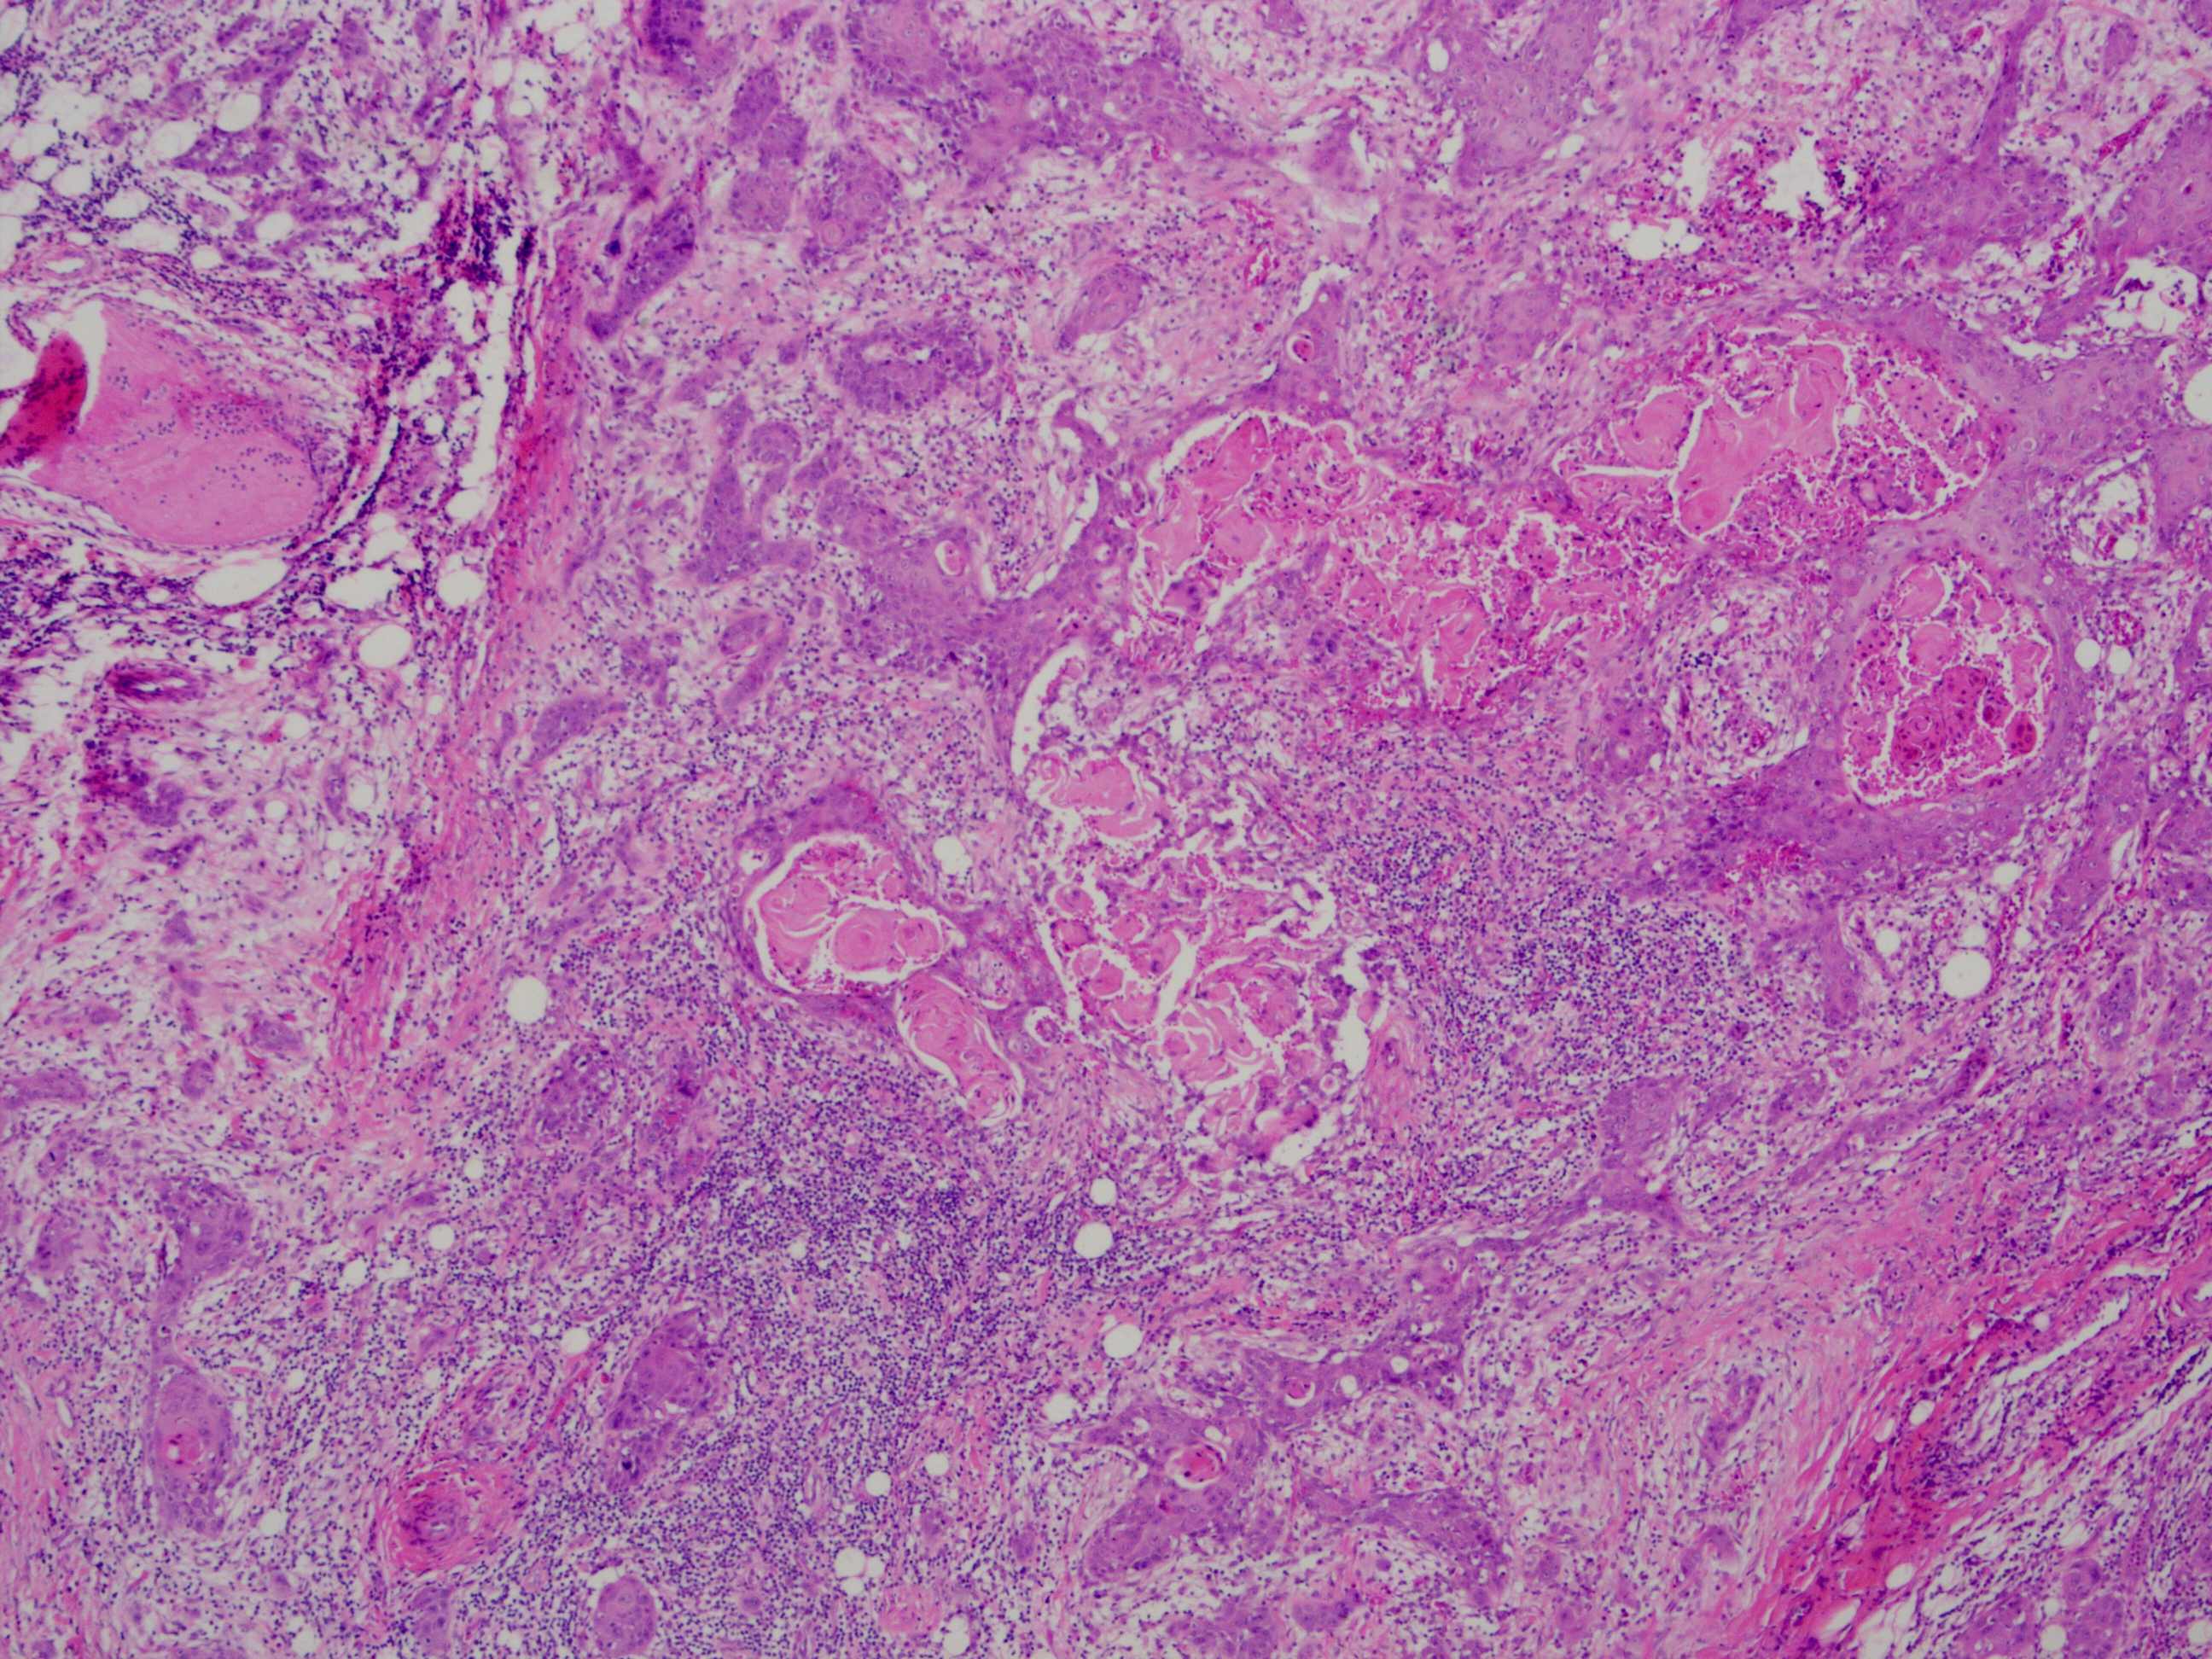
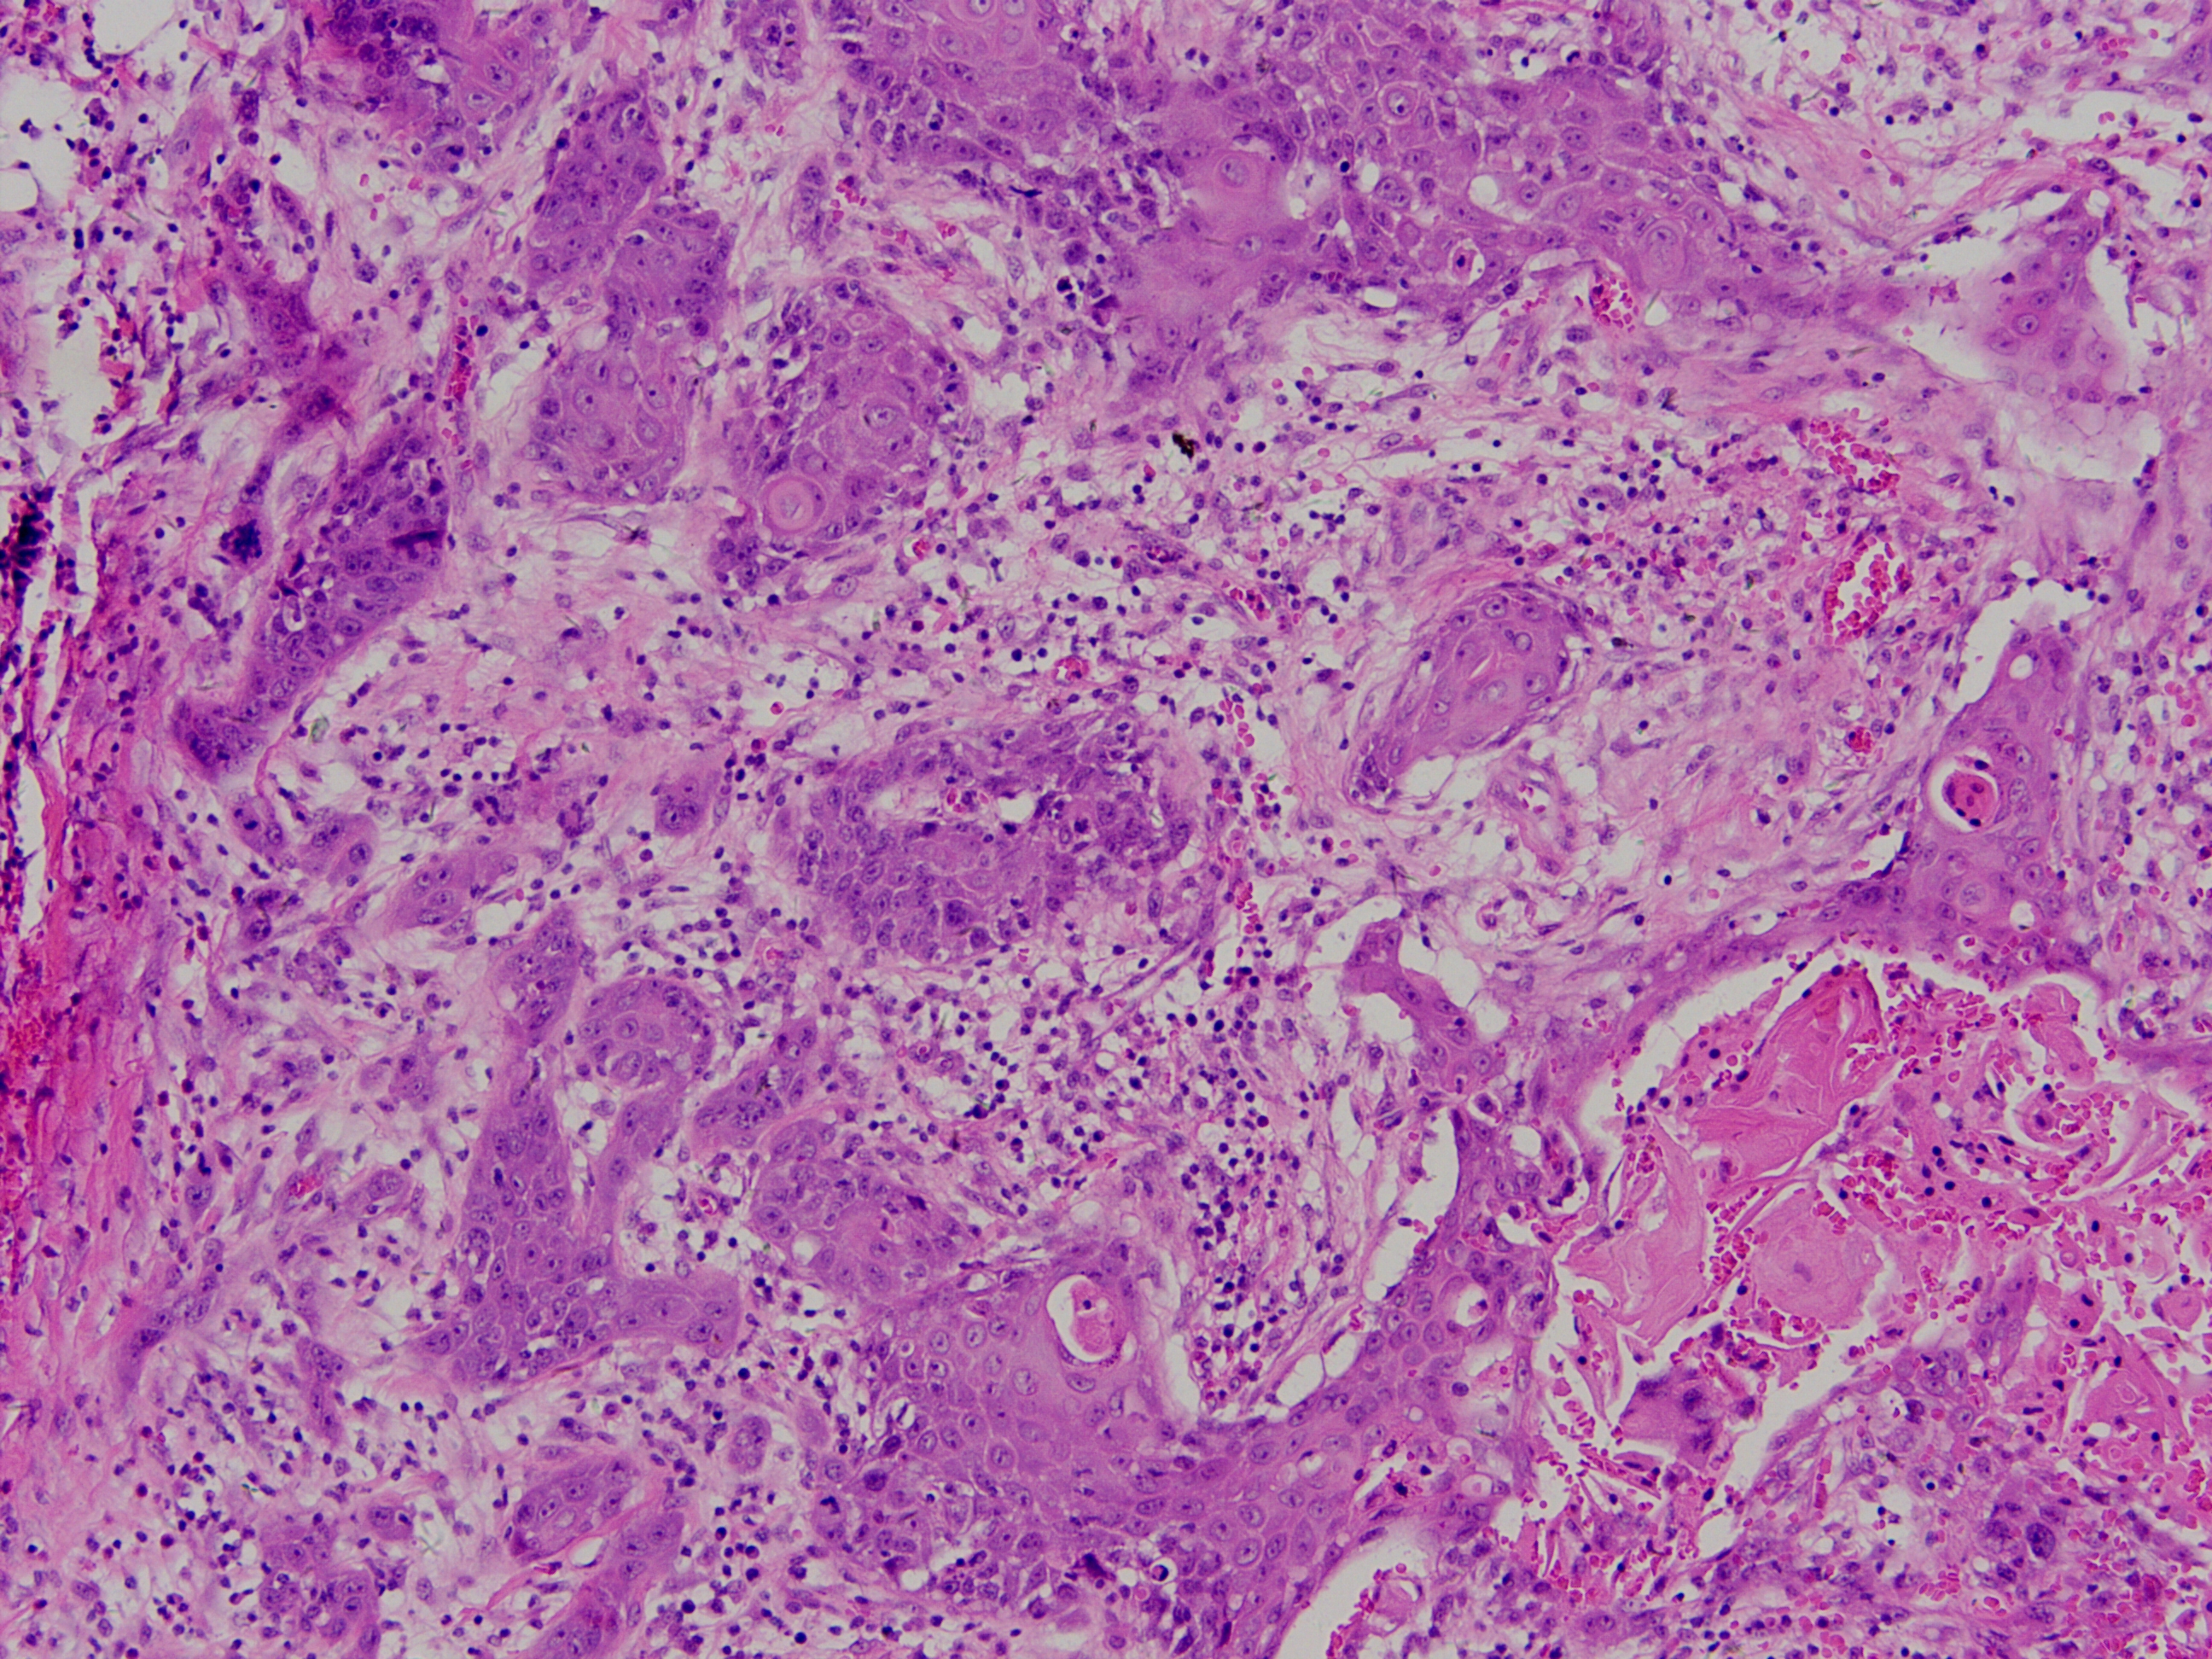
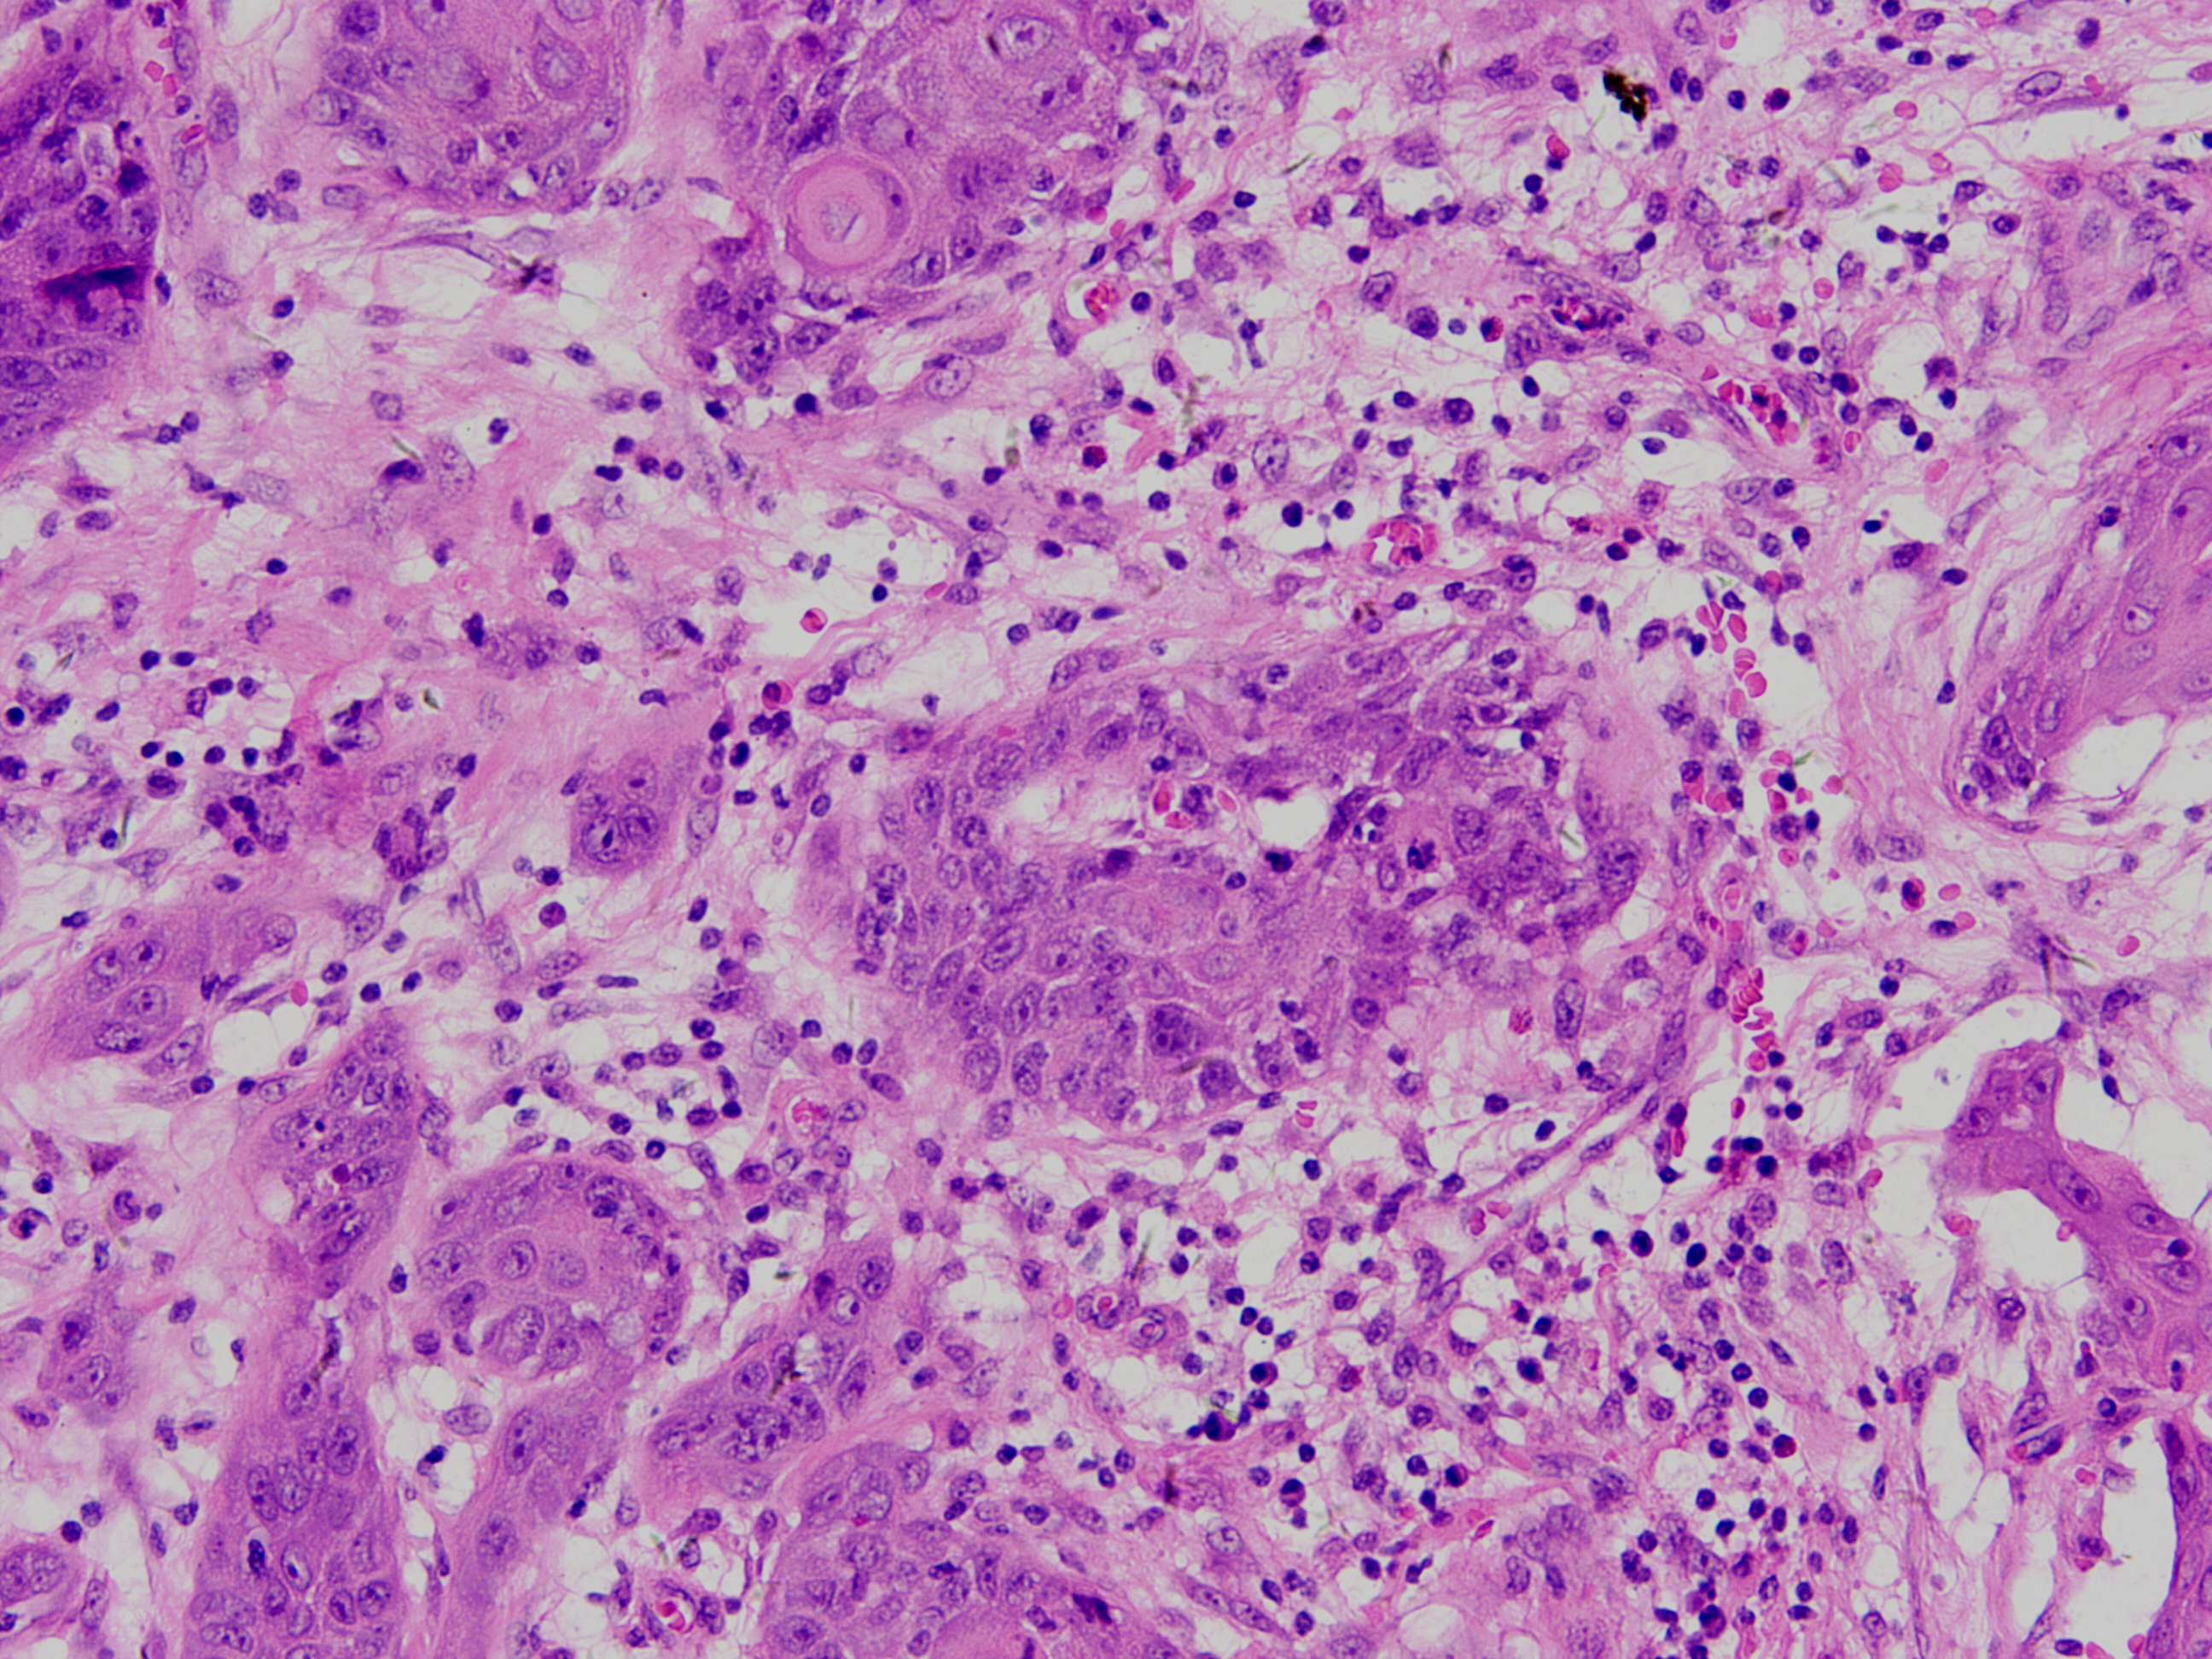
Paraffin section from the gingiva or jaw, H&E: three views of one area from the lesion at ×40, ×100 and ×200, in that order.
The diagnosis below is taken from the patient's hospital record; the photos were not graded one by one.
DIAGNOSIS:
Squamous cell carcinoma, poorly differentiated.